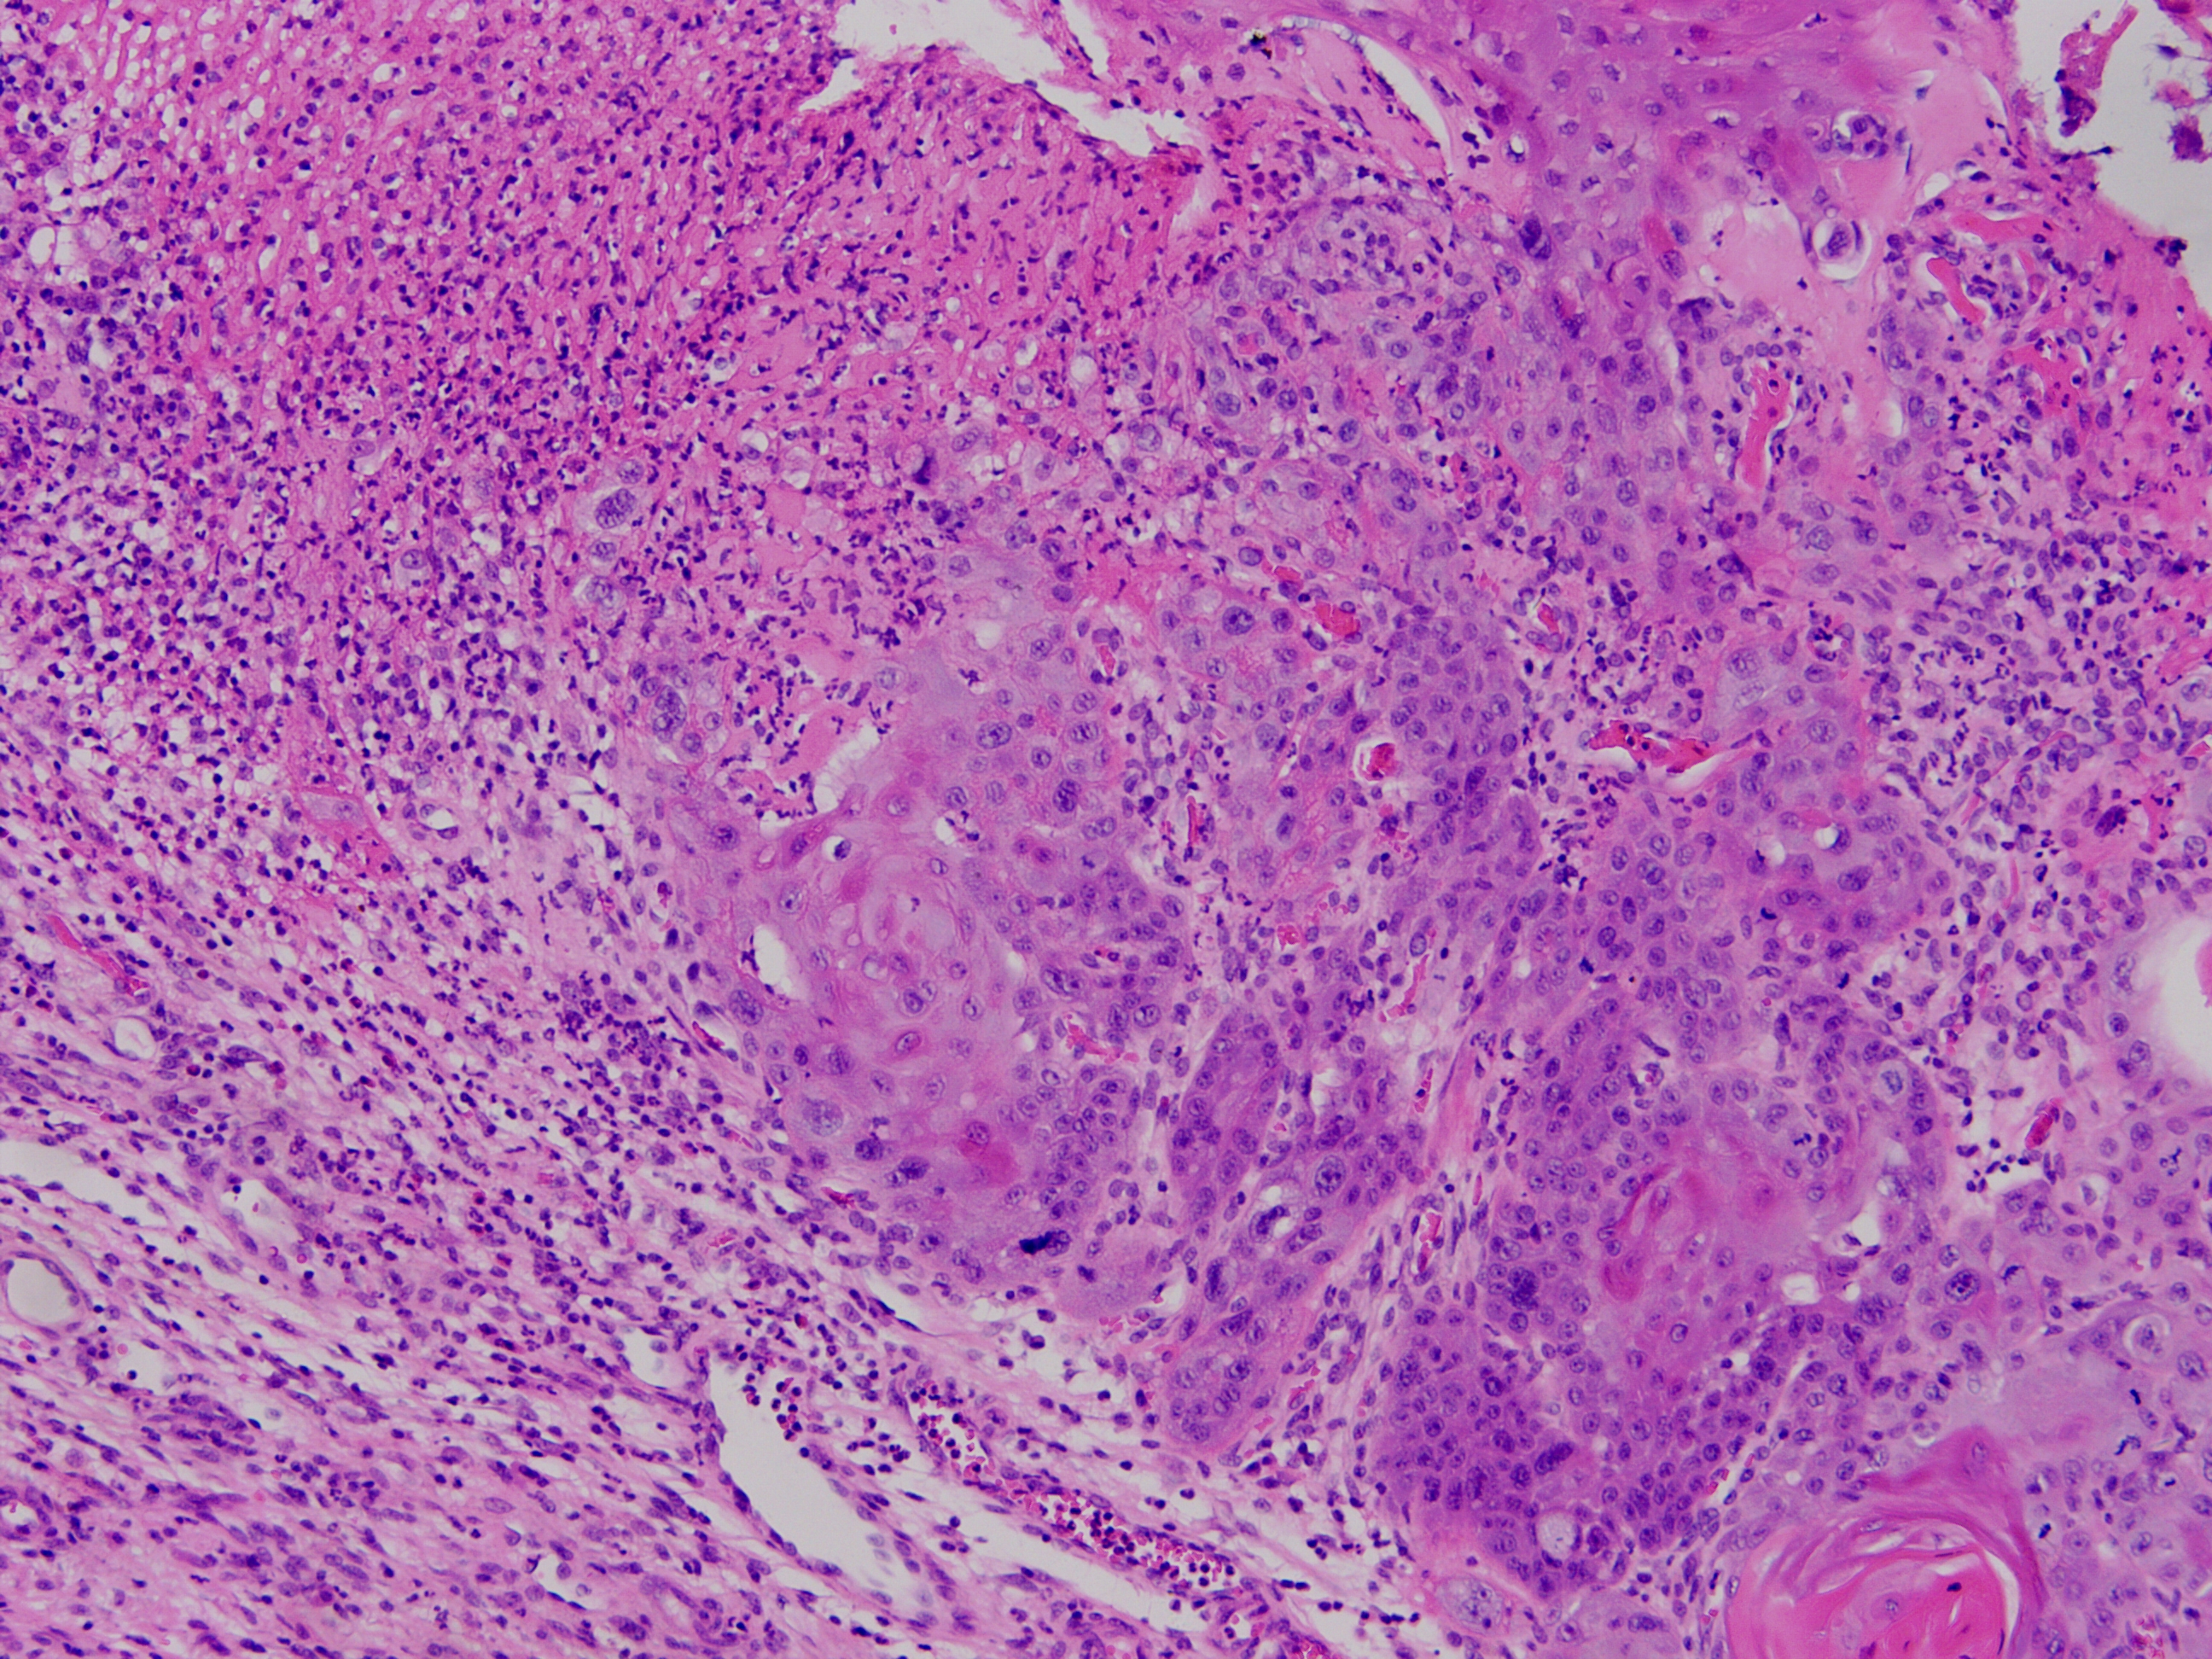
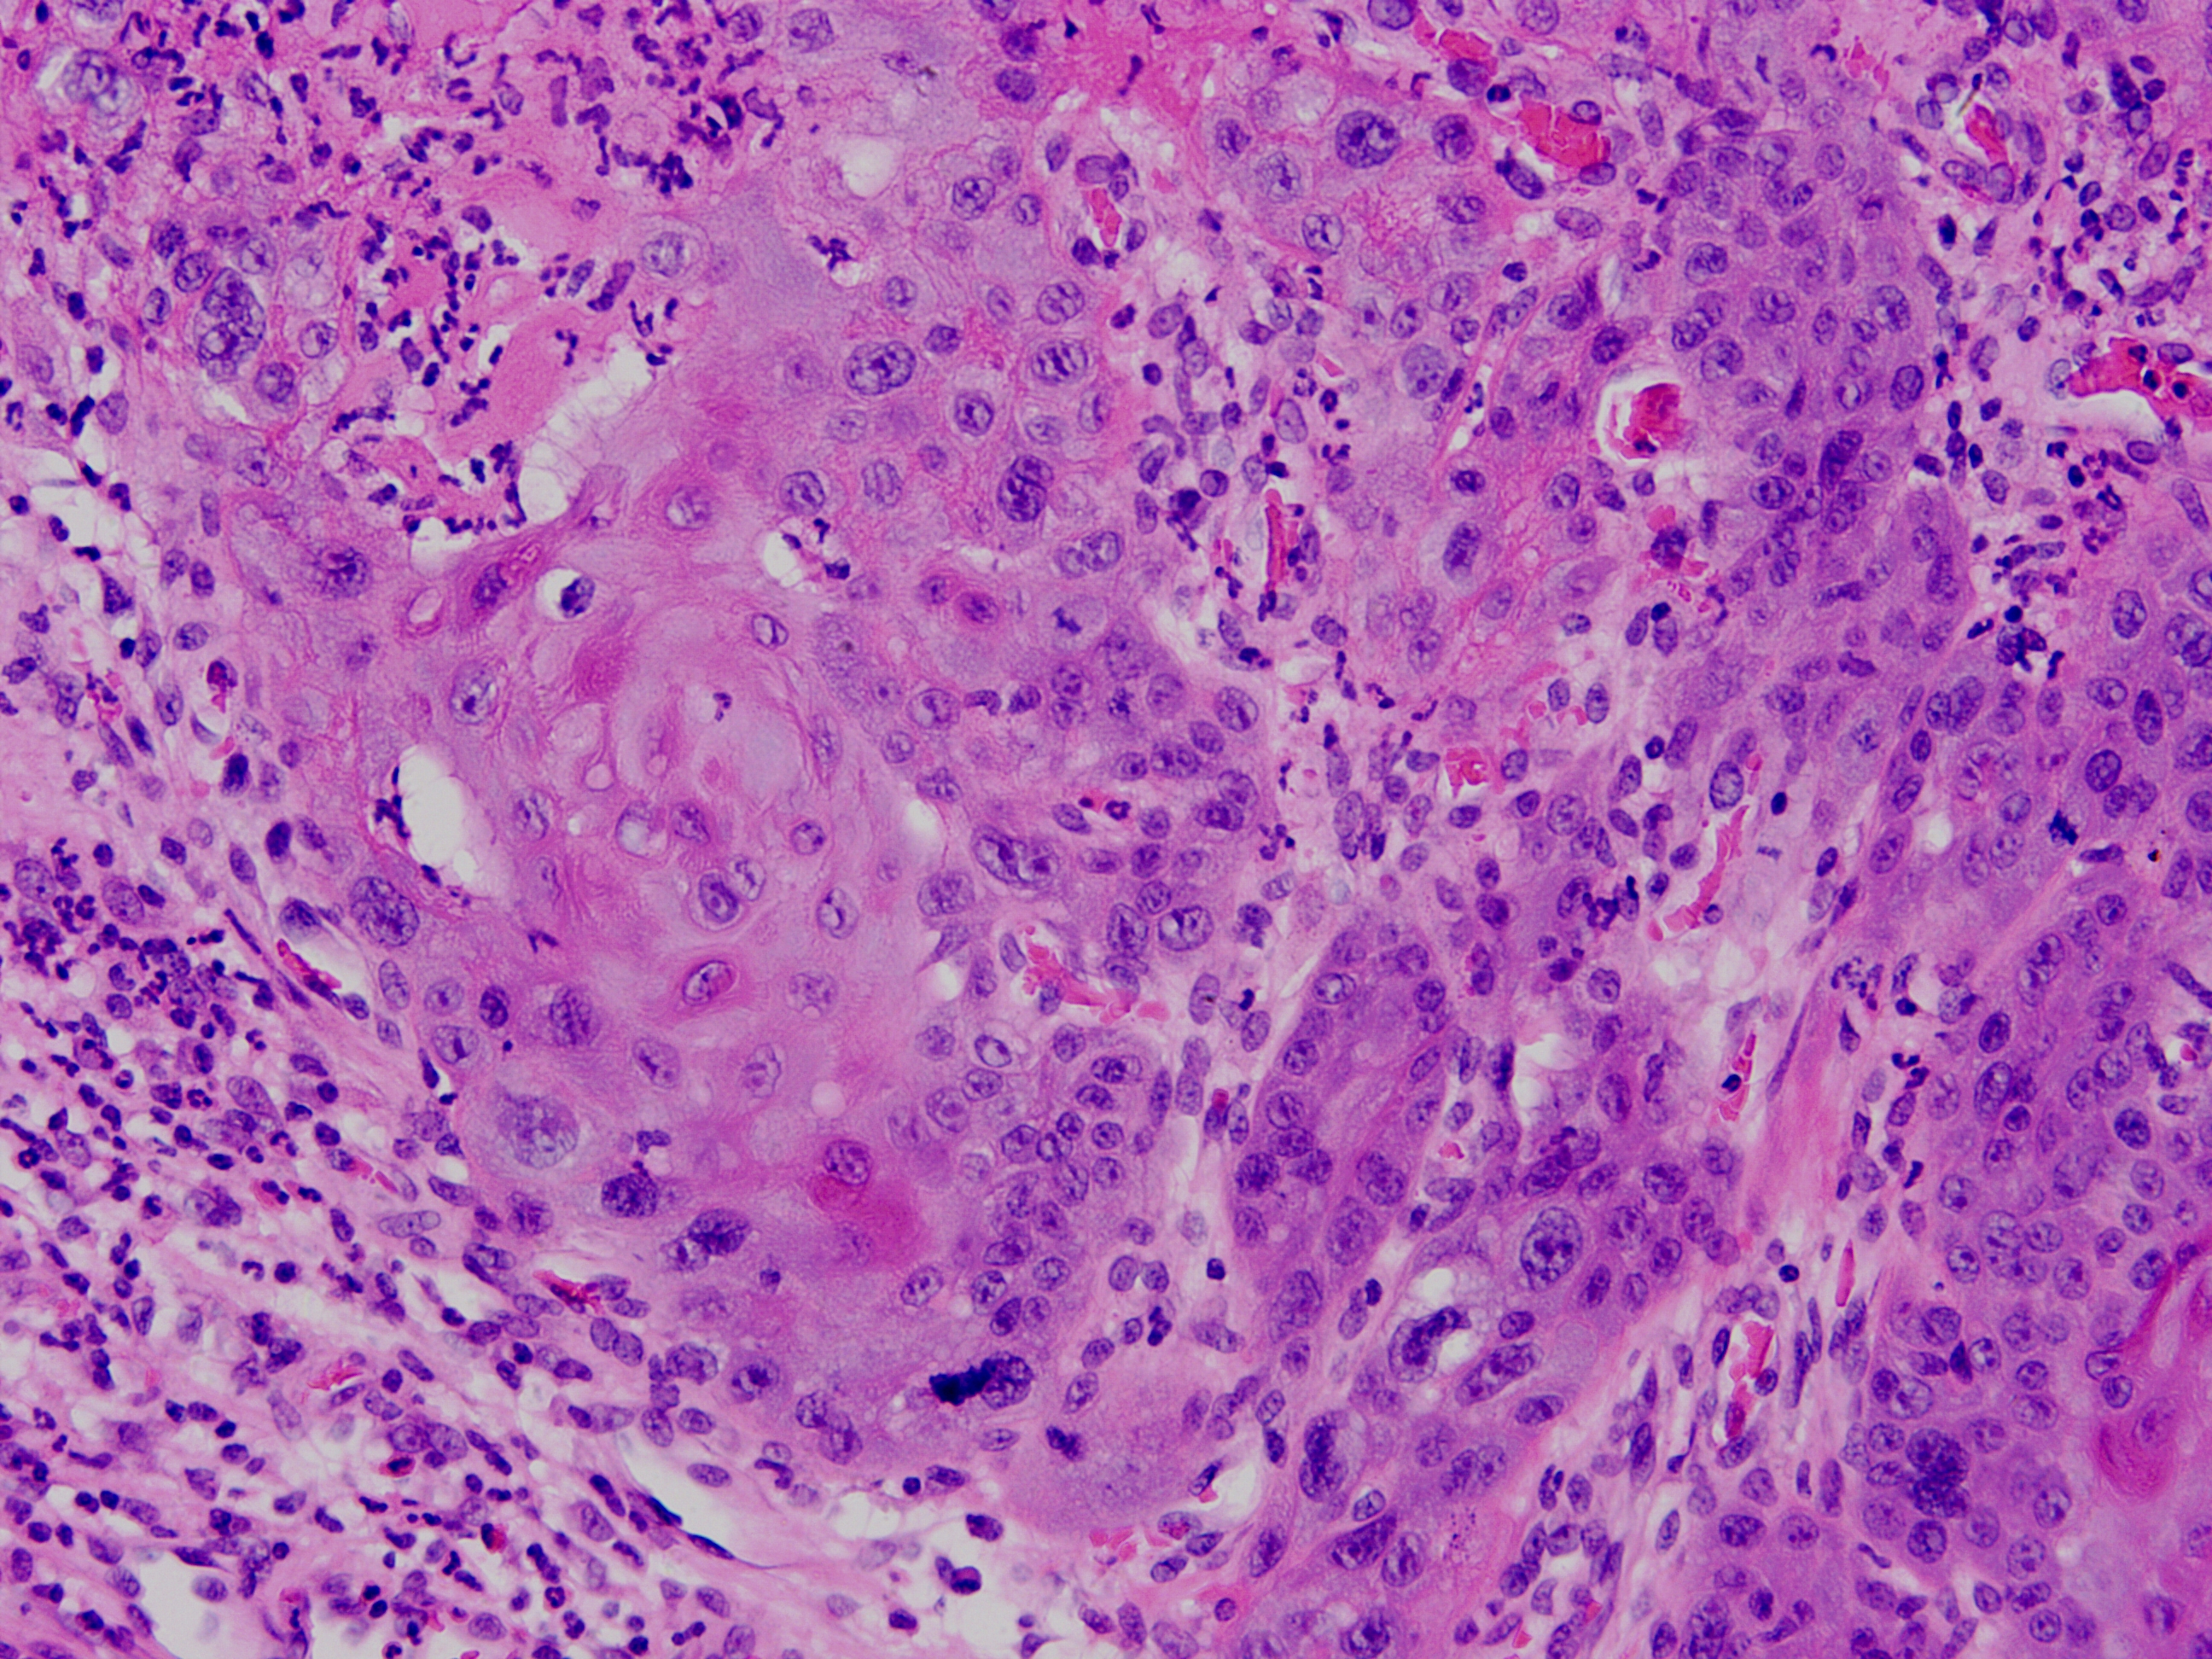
H&E section from the tongue showing the core of the tumor.
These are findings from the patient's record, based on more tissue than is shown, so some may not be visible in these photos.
The recorded diagnosis is well differentiated squamous cell carcinoma (G1). No evidence of perineural invasion or vascular invasion is recorded. The record gives the surgical margin as negative.